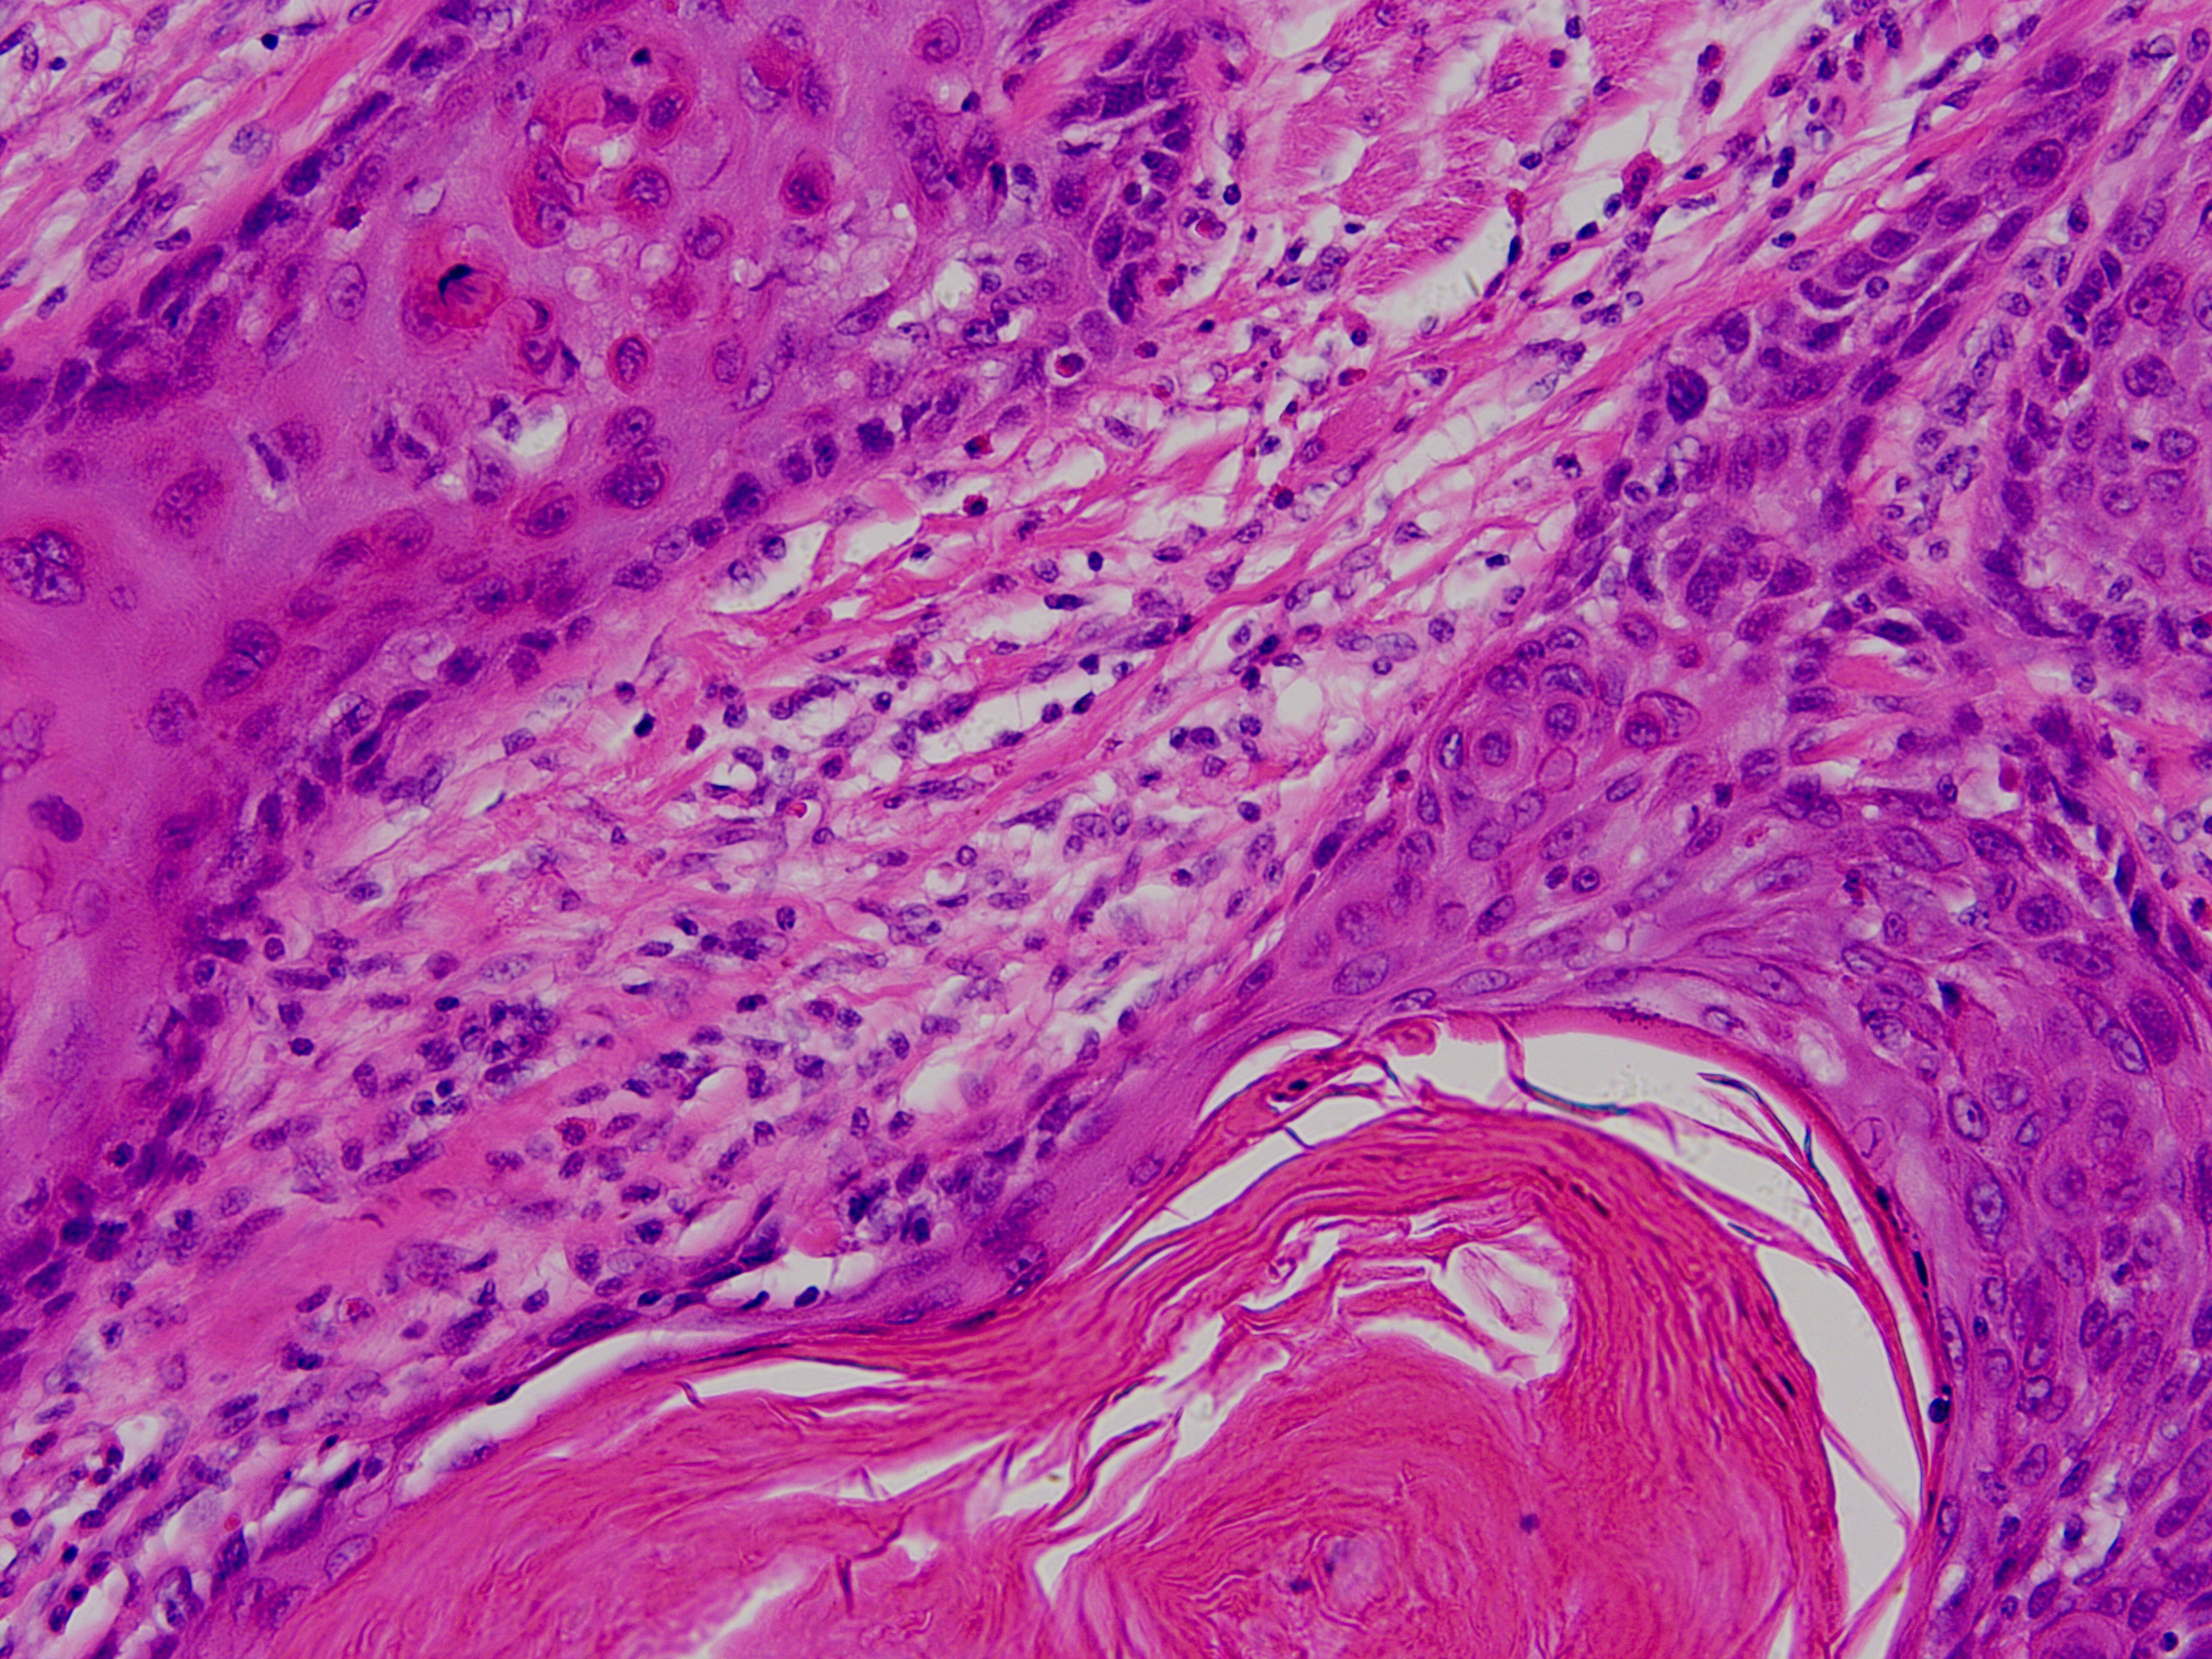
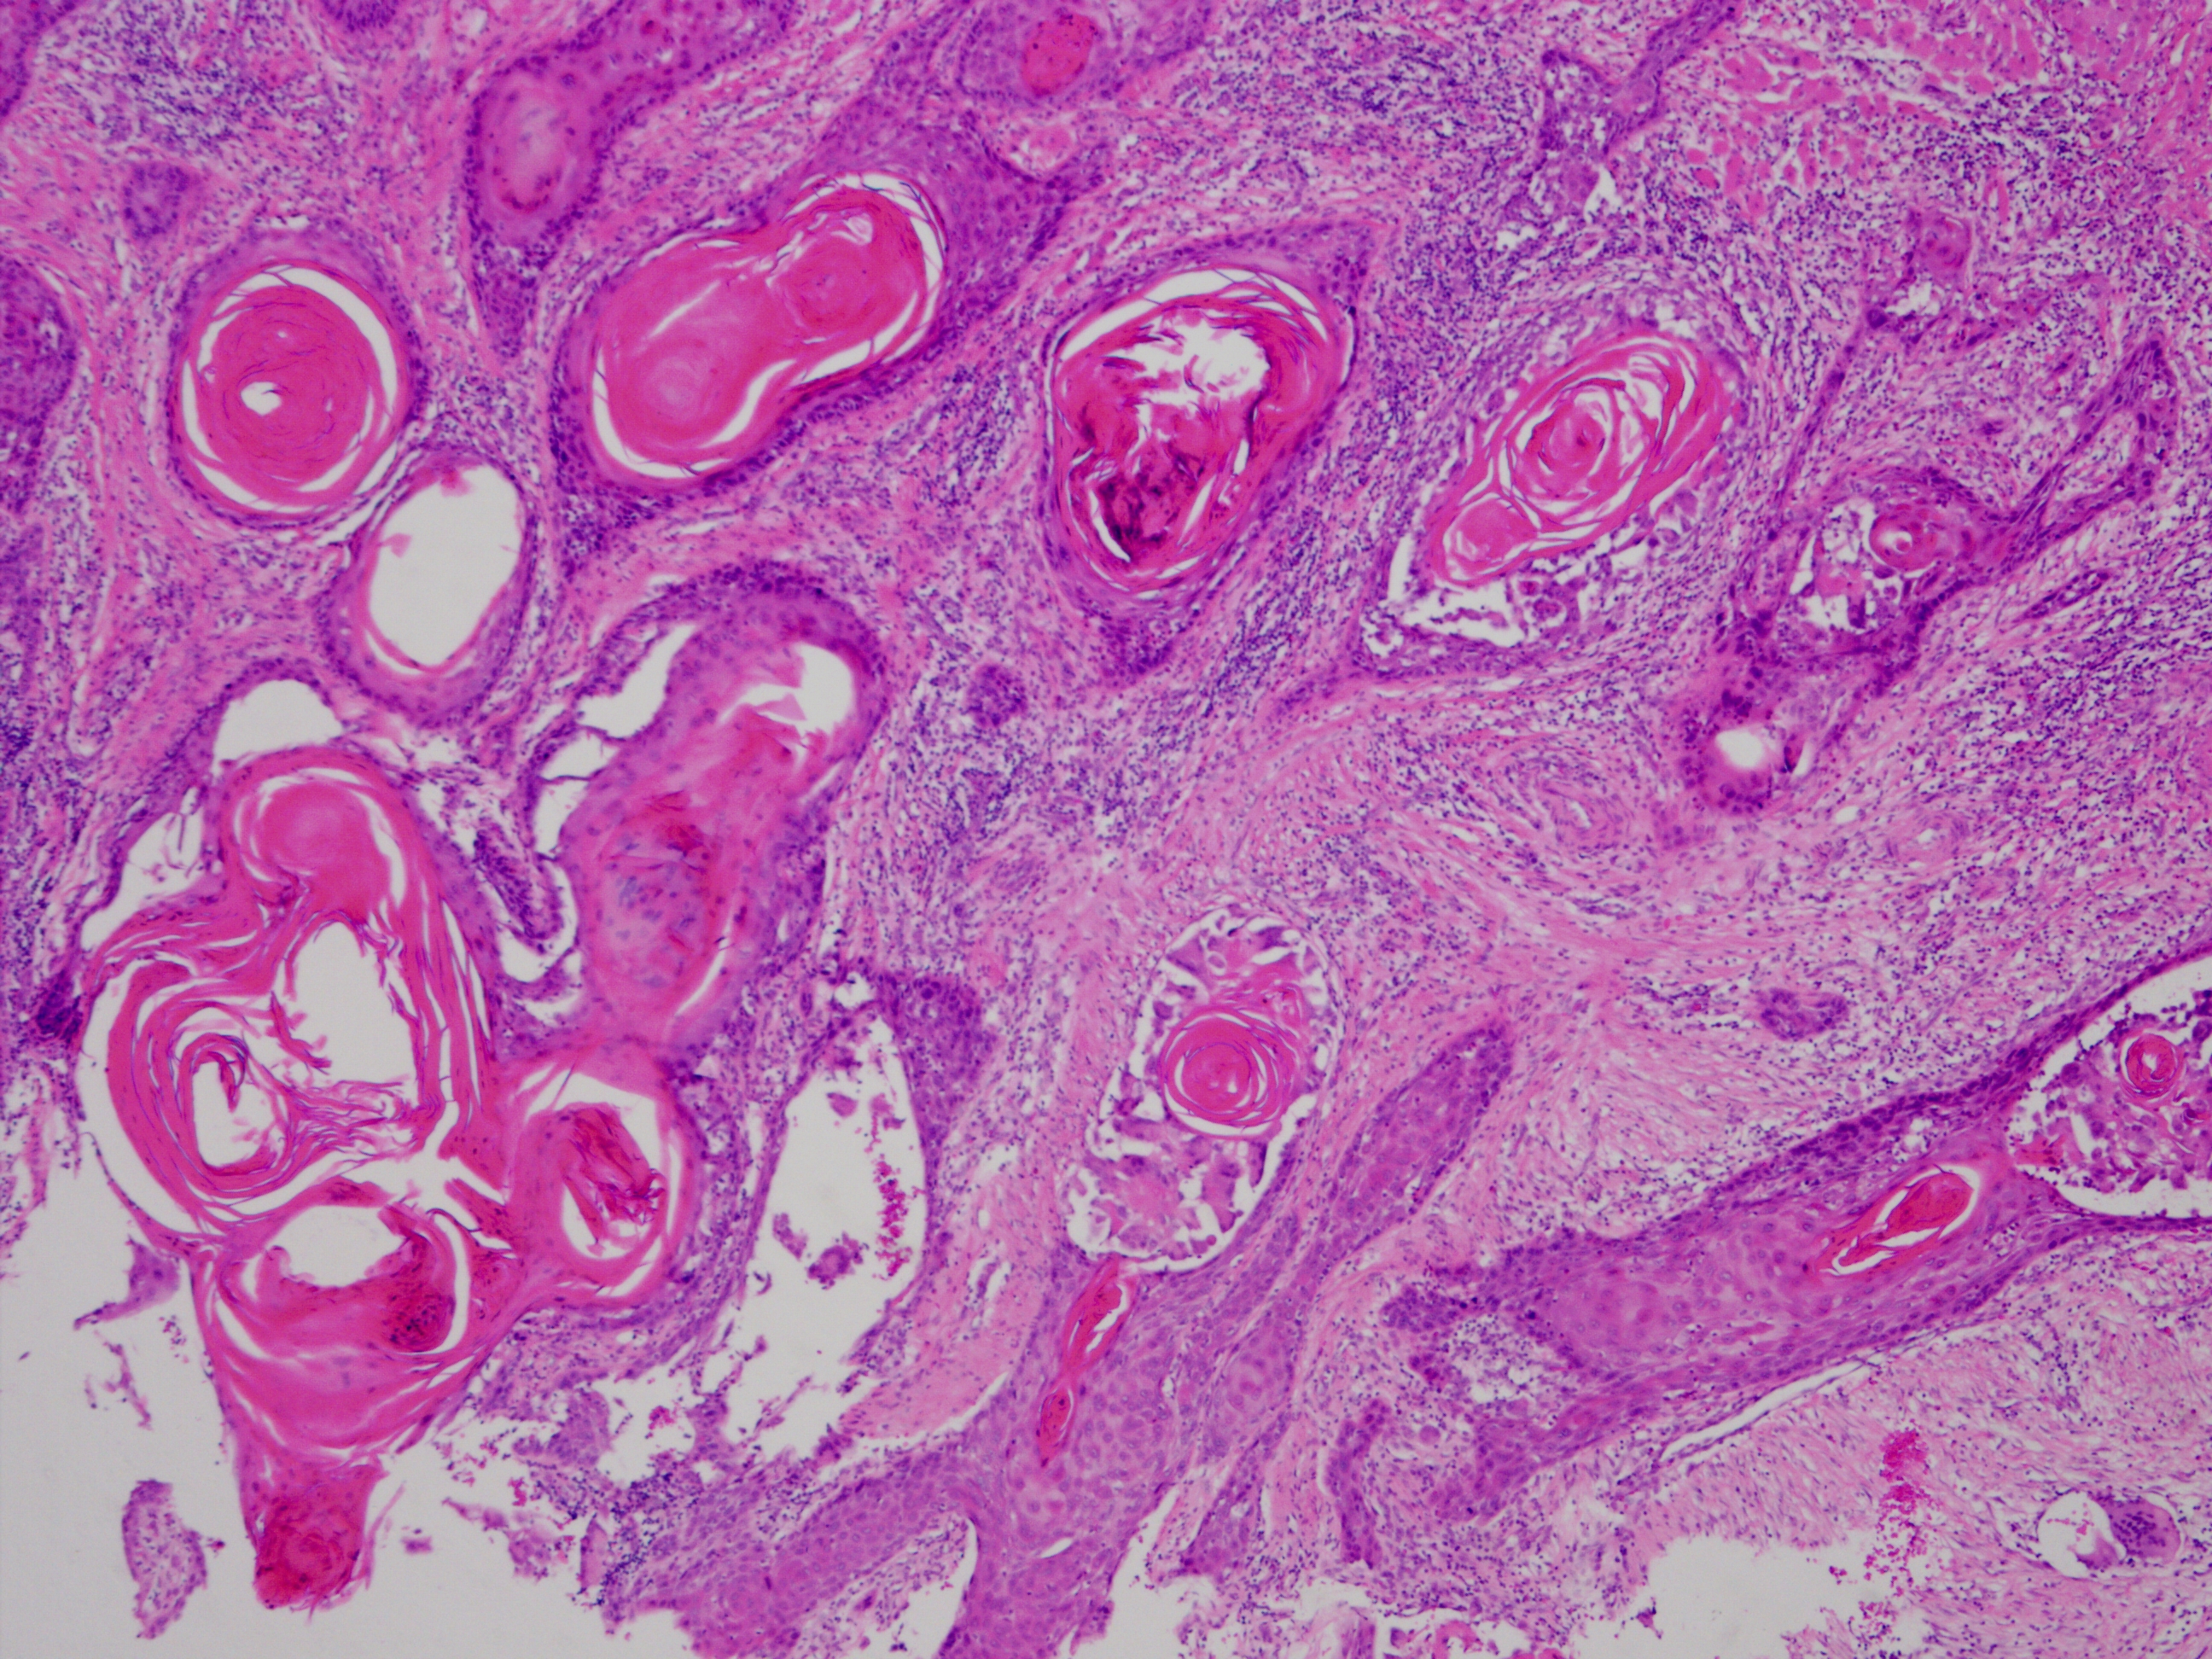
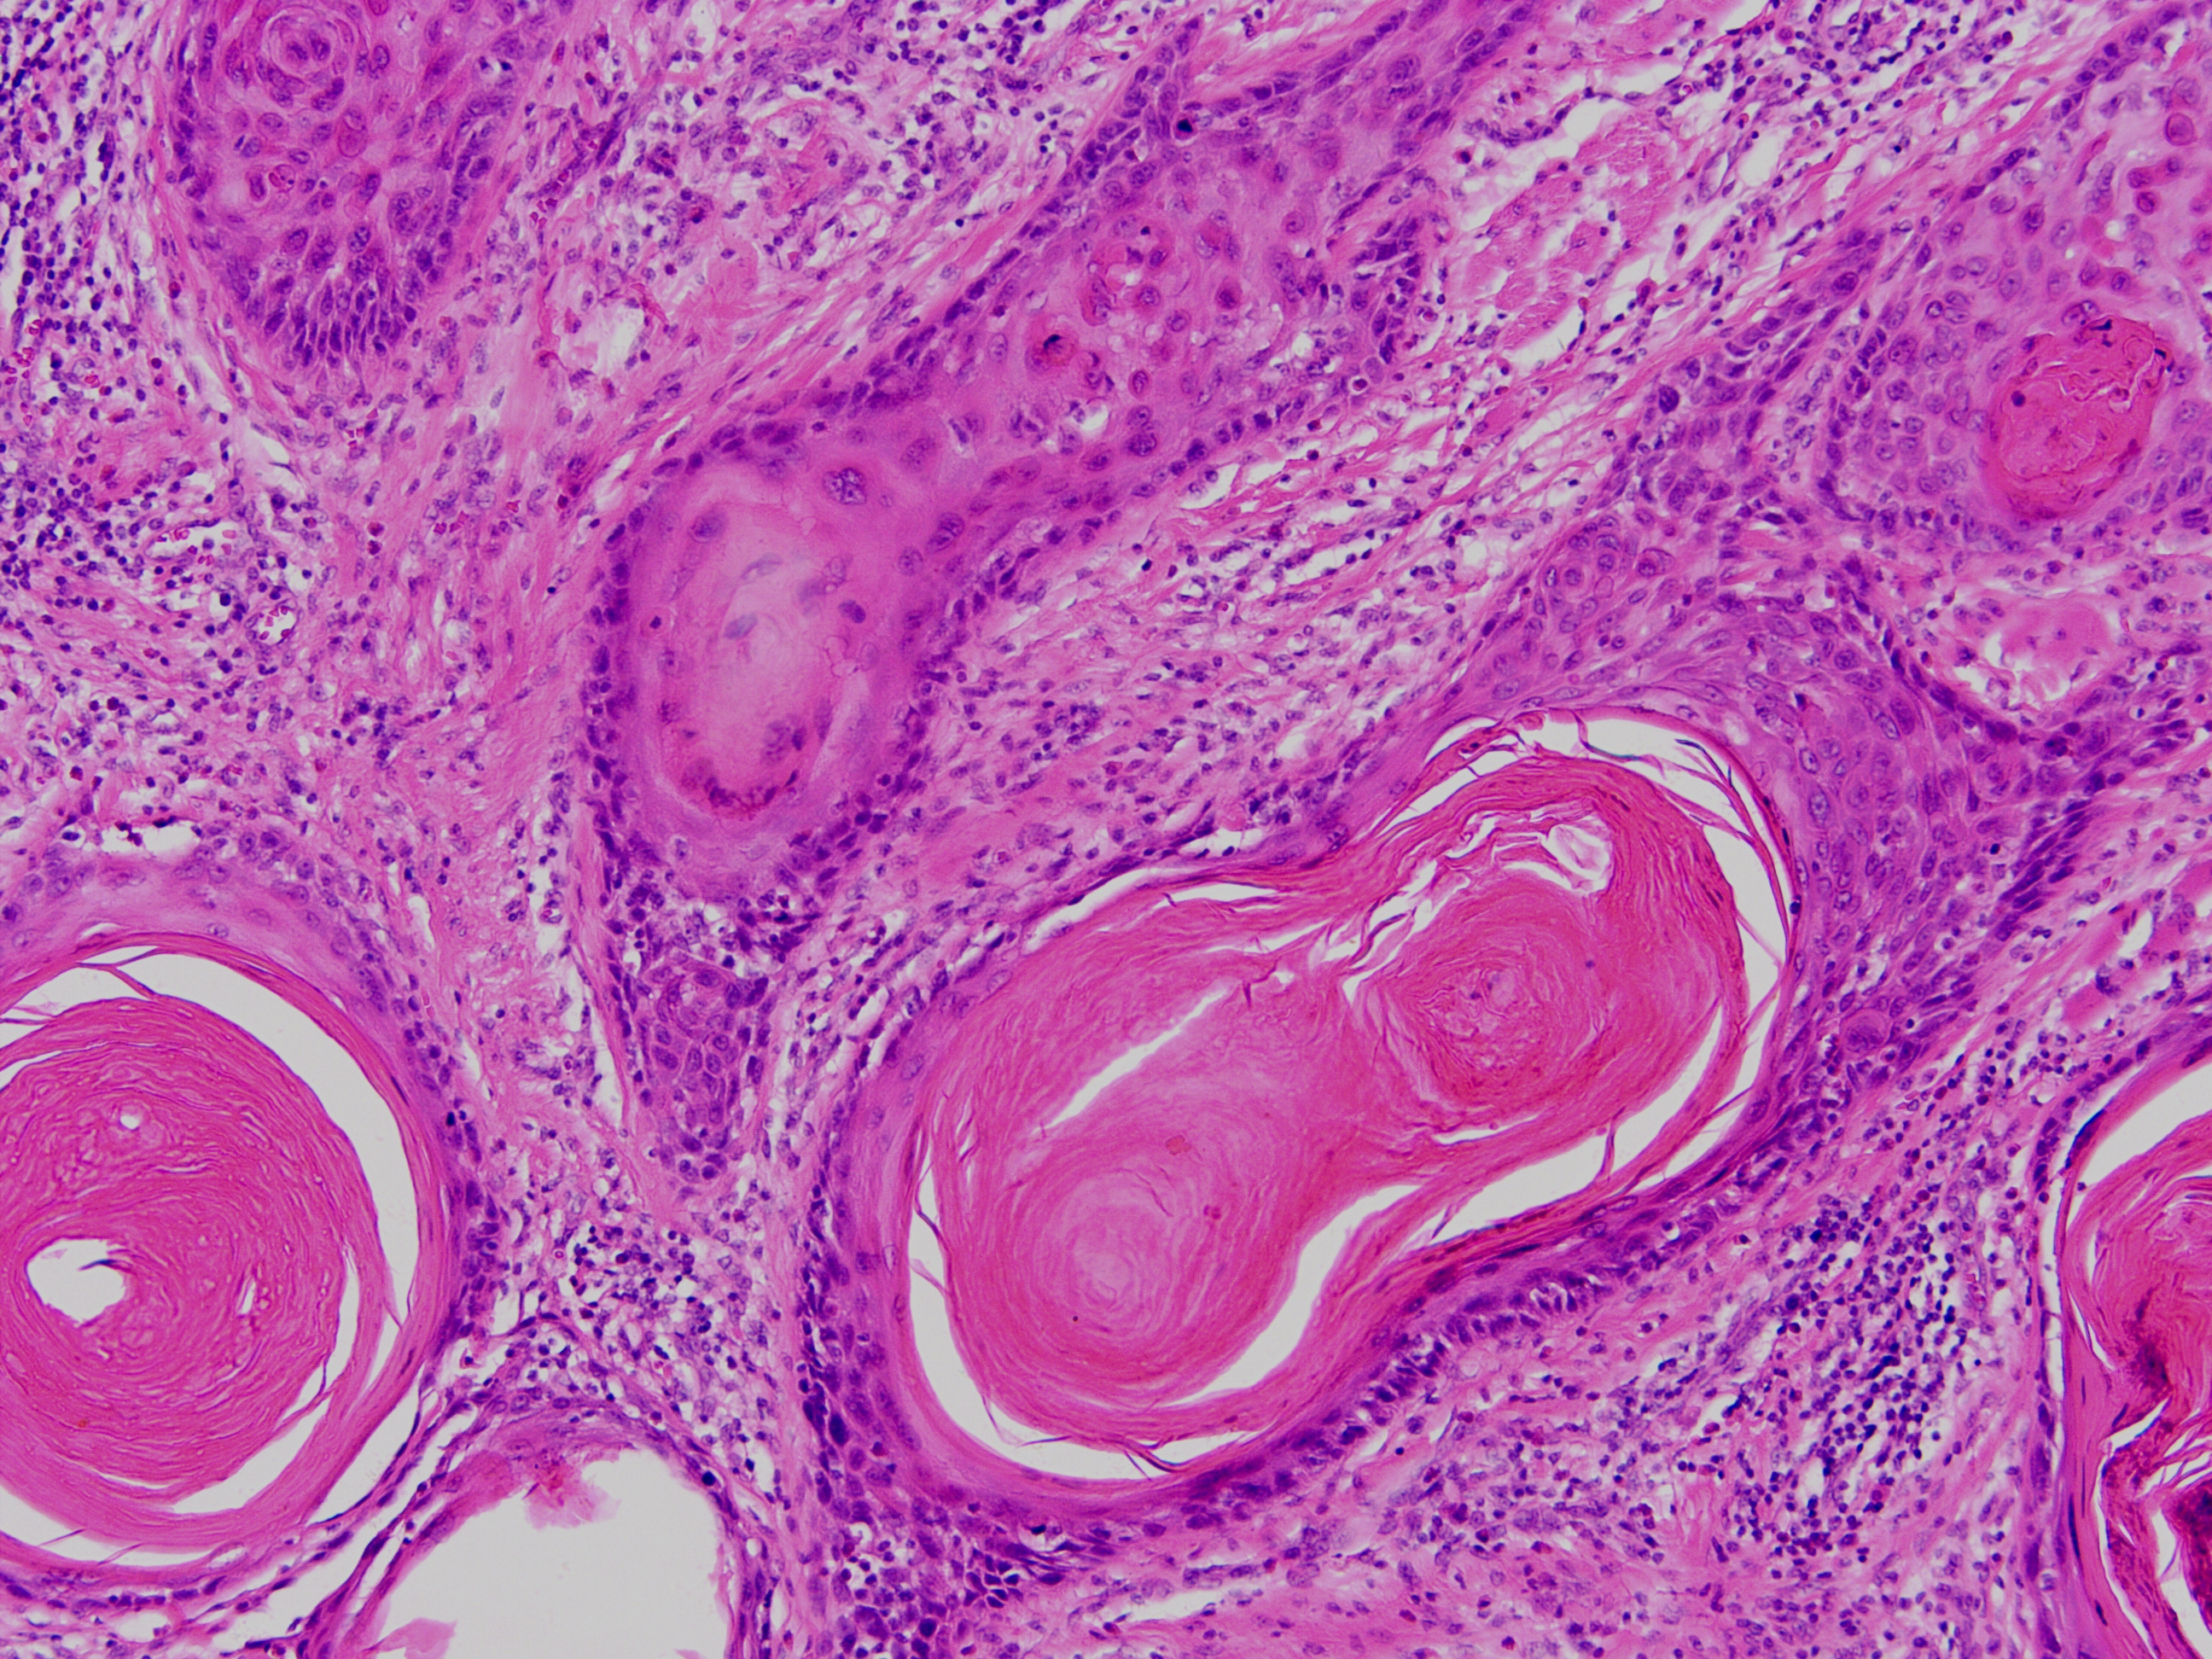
Paraffin section from the gingiva or jaw, H&E: three views of one area from the tumor core using 20x, 4x and 10x objectives, in that order.
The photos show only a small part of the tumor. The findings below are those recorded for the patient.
Diagnosis: oral squamous cell carcinoma
Differentiation: moderately differentiated
Perineural invasion: not recorded
Vascular invasion: not recorded
Lymph node metastasis: recorded
Resection margin: clear of tumor